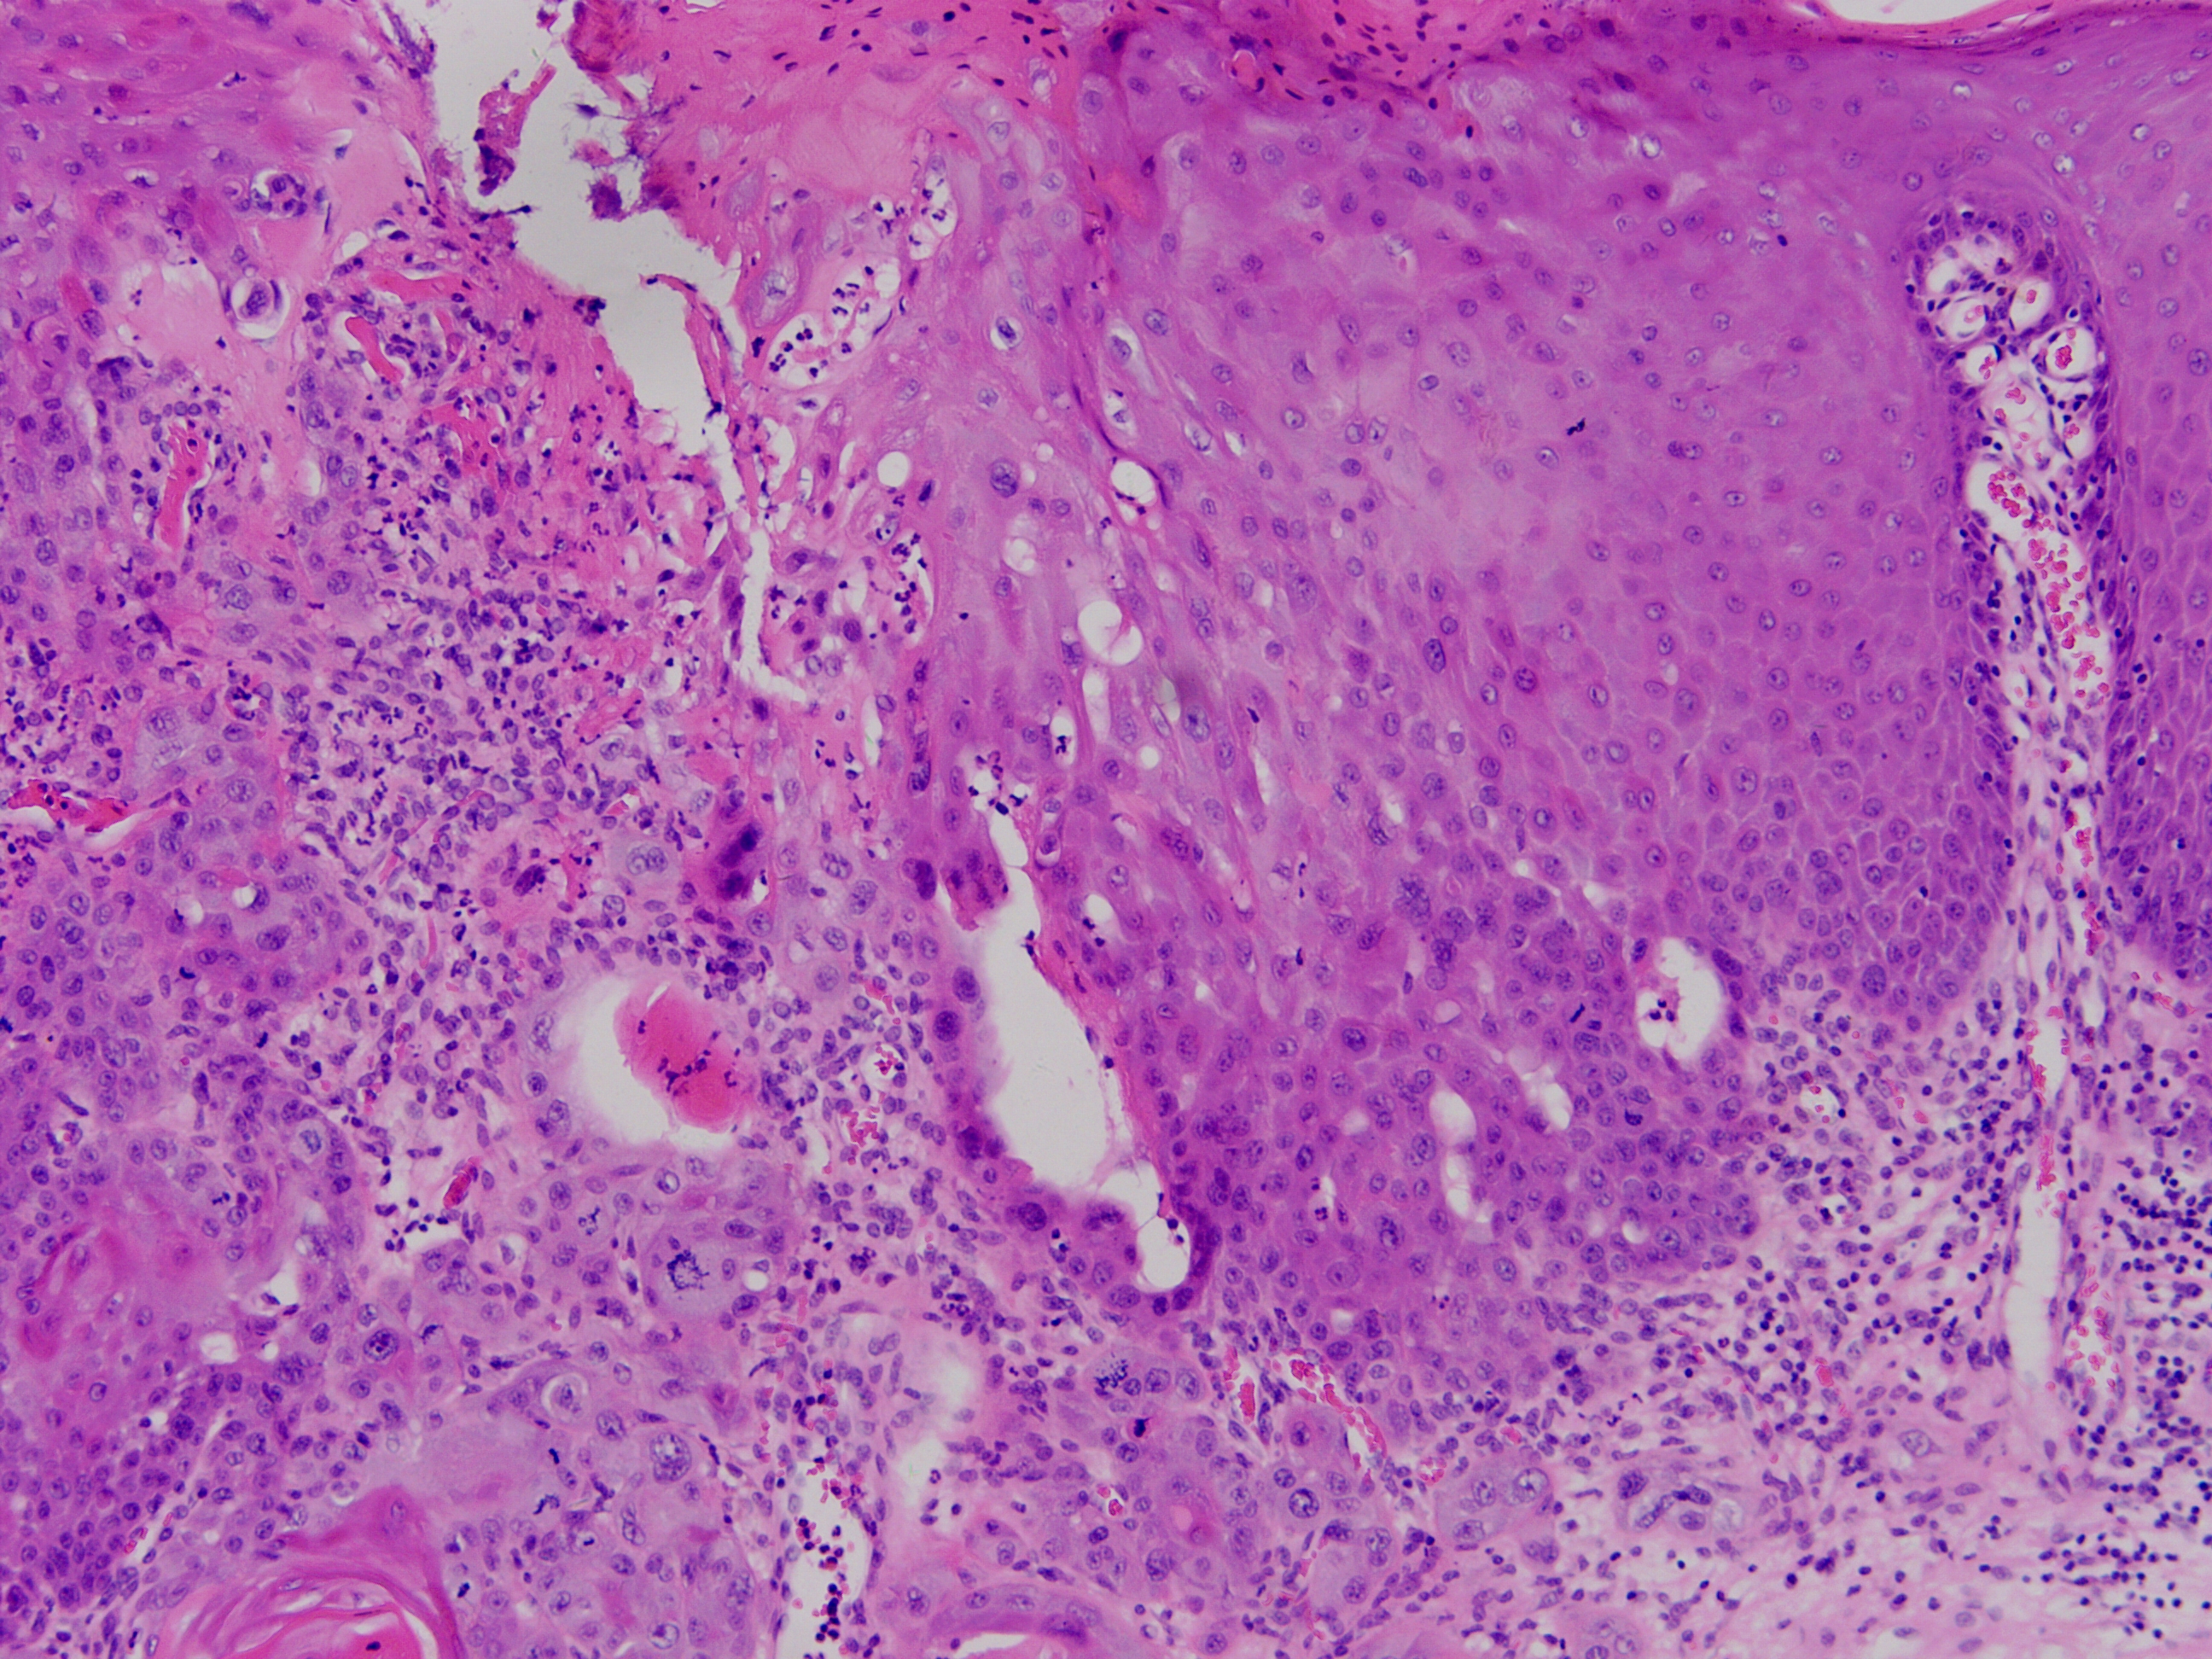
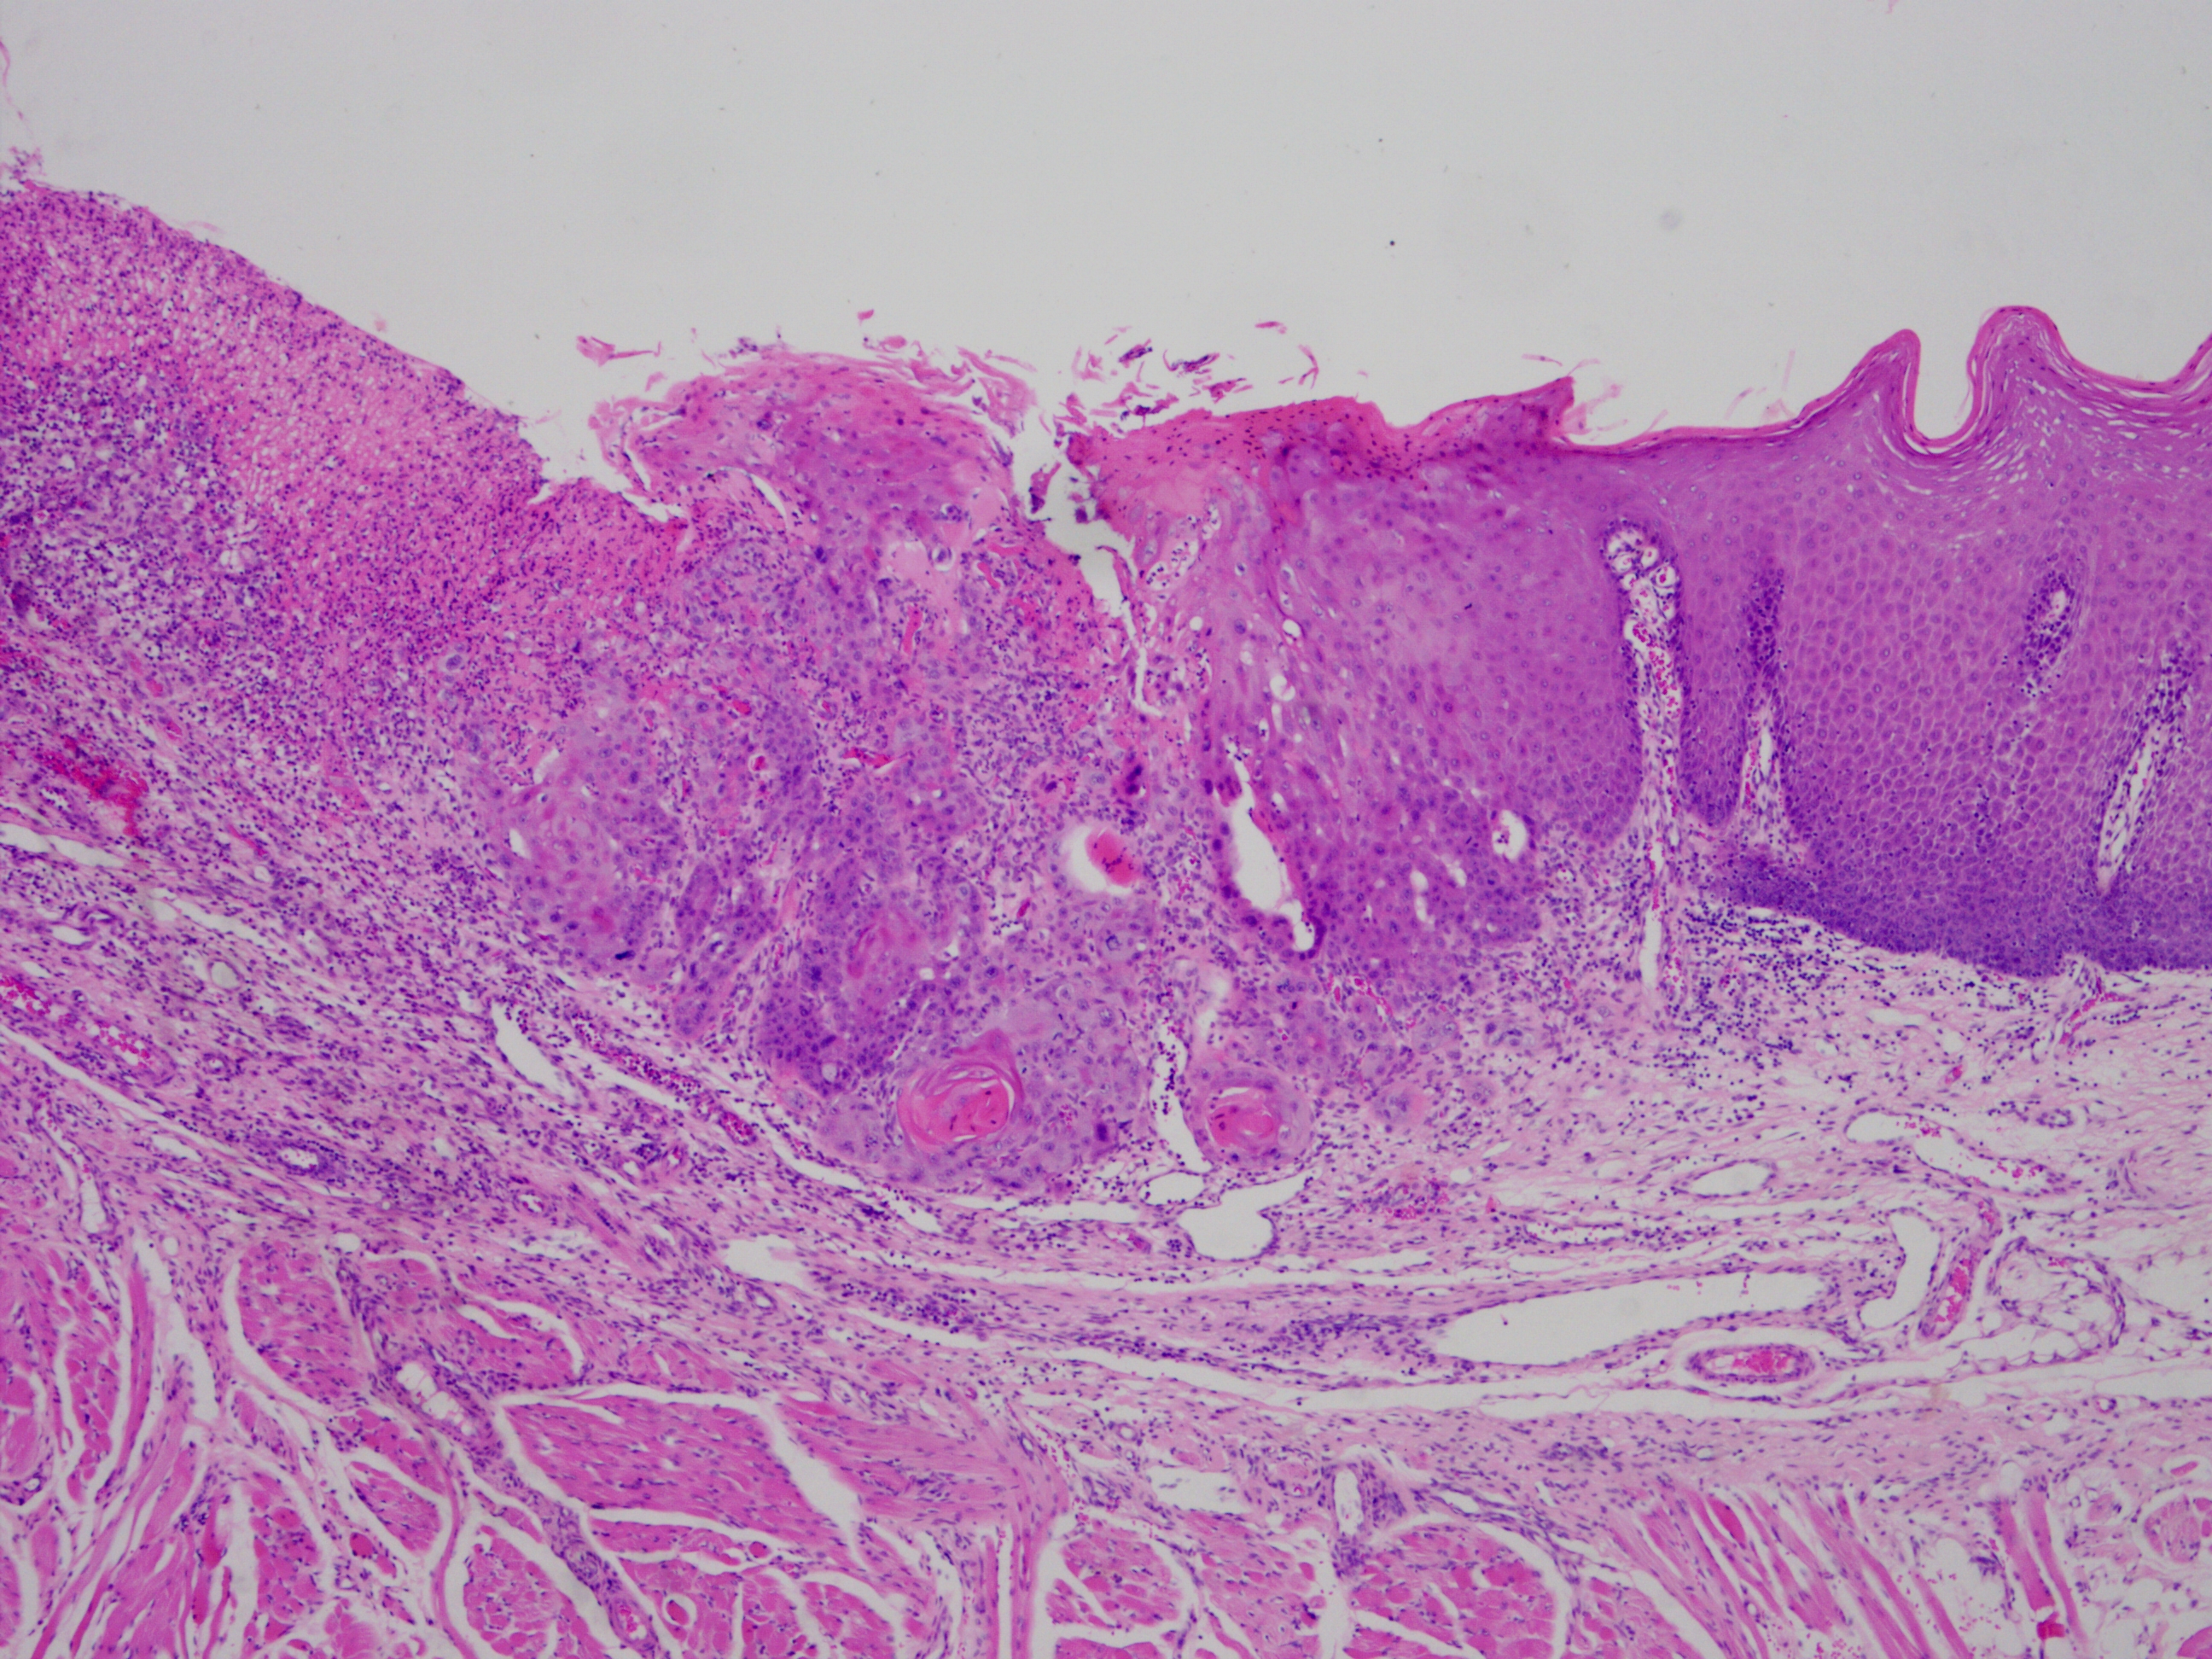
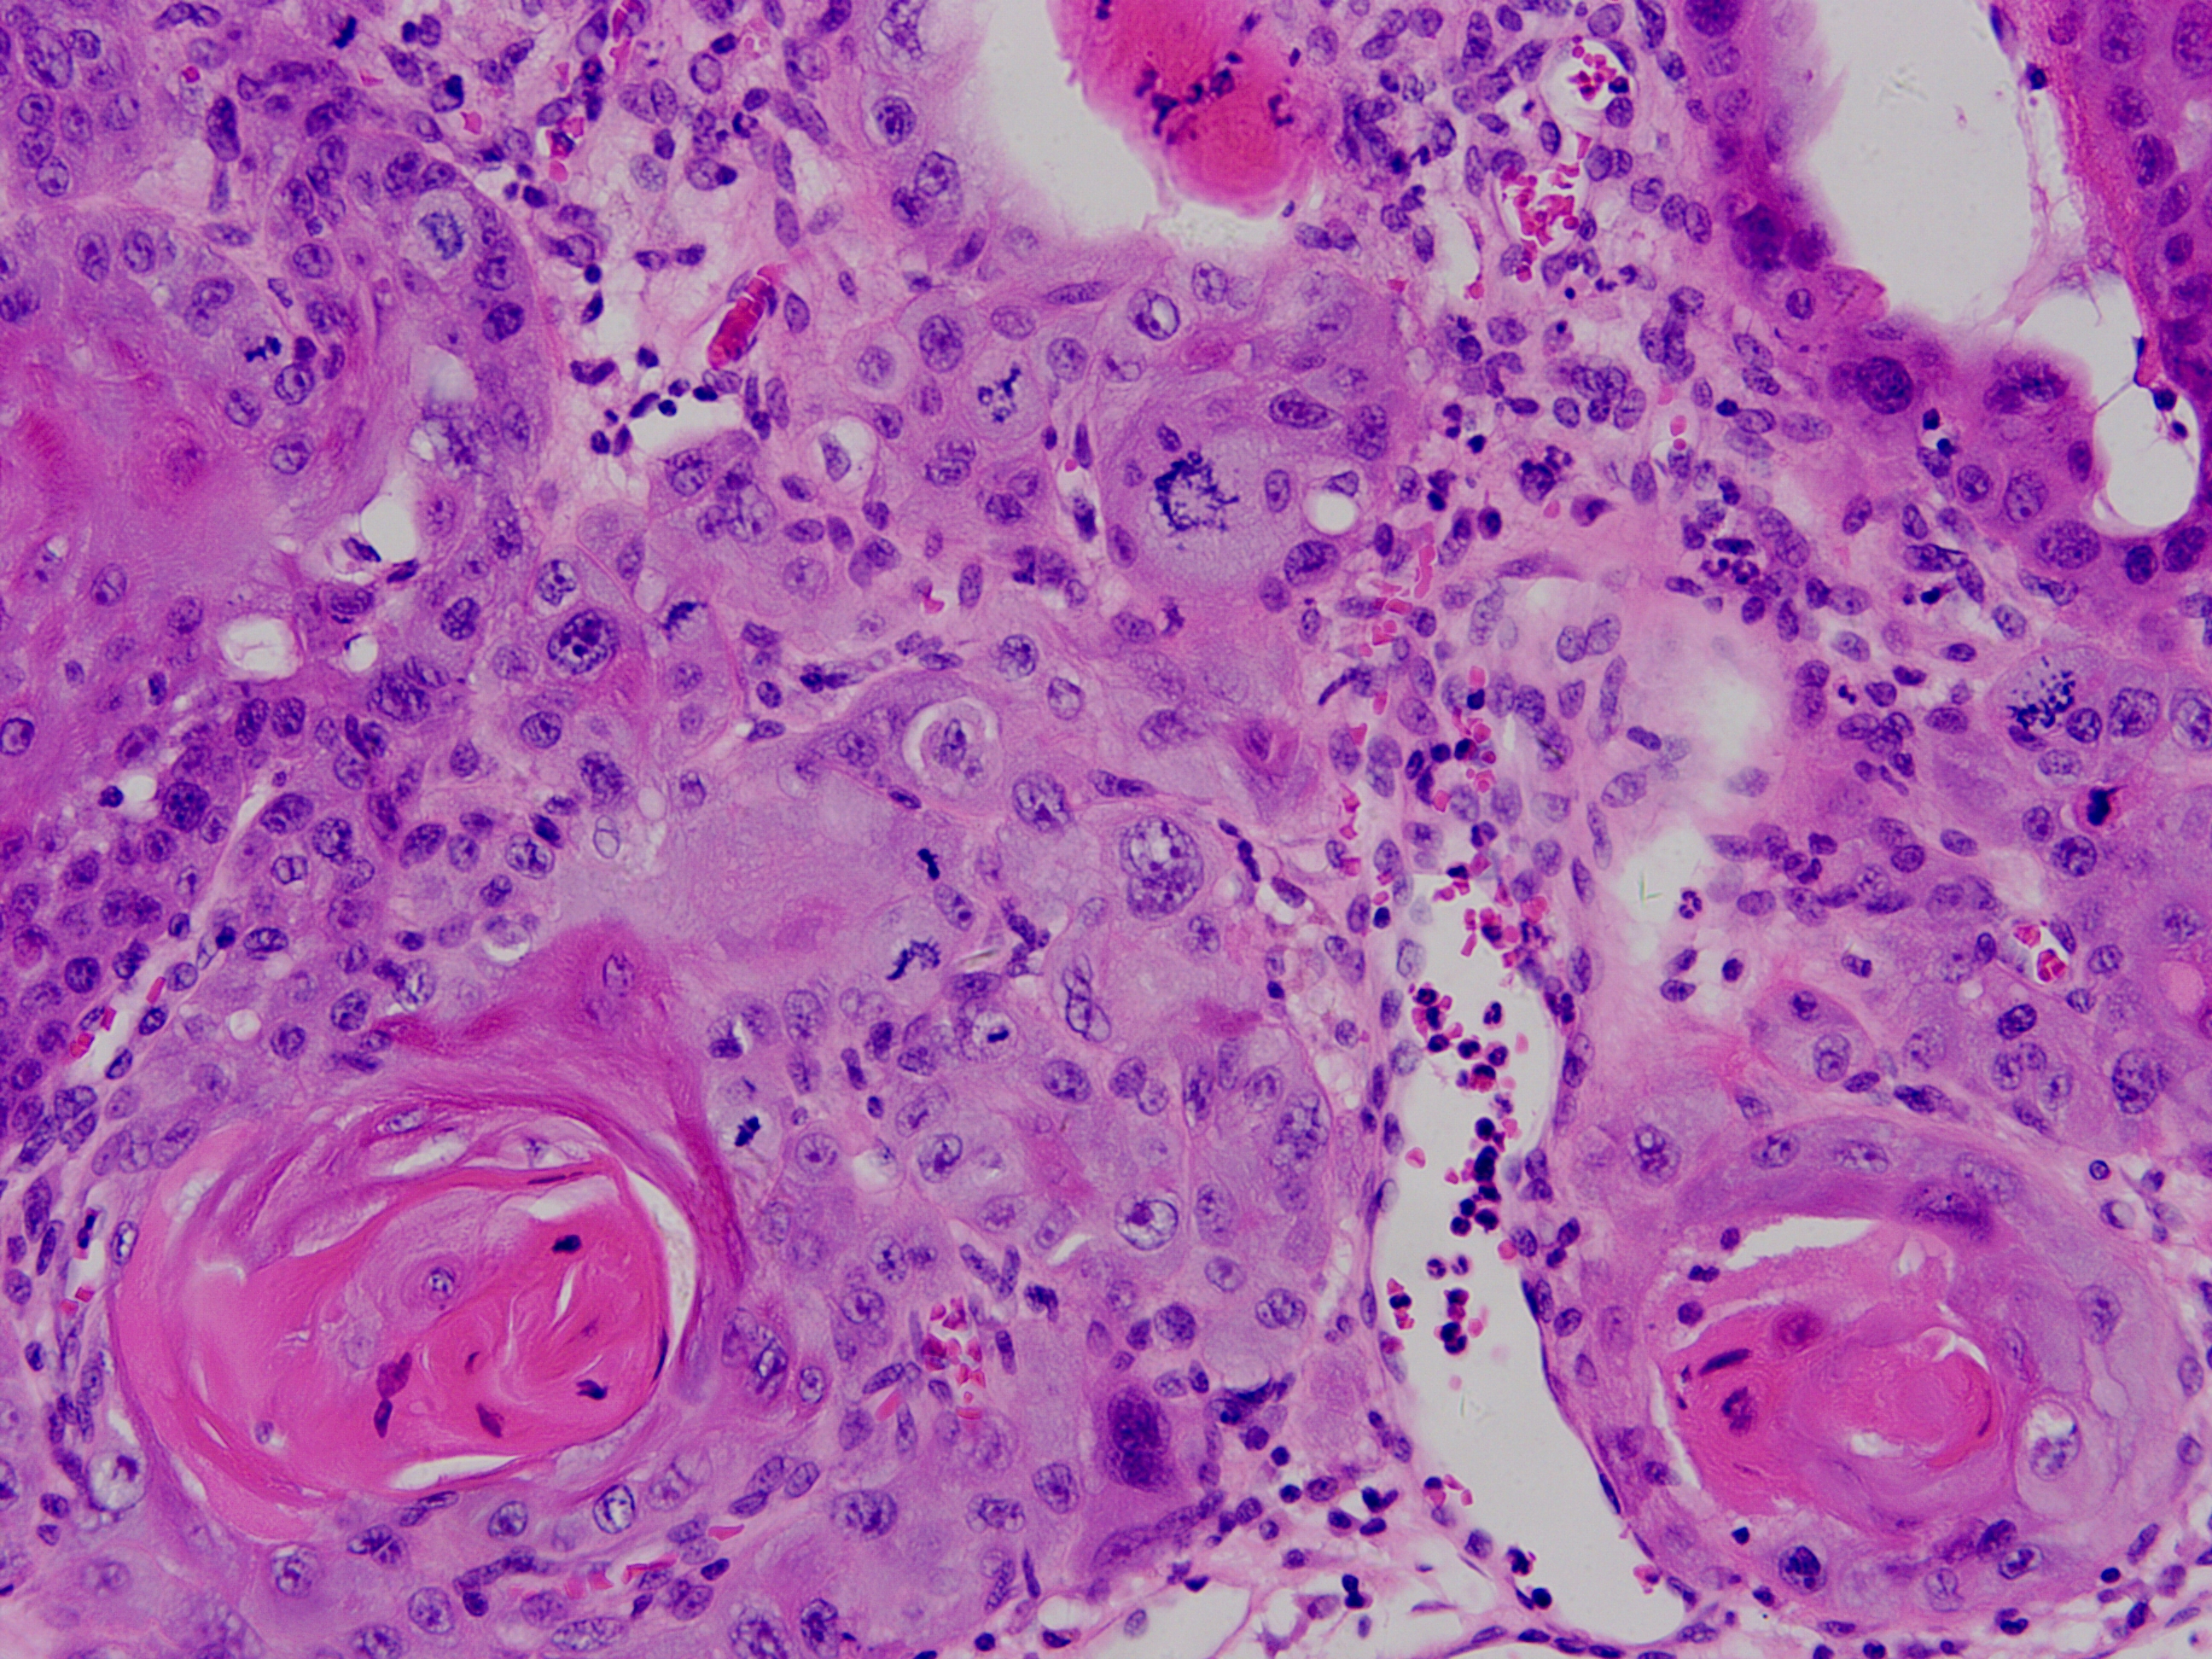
Hematoxylin and eosin section from the tongue, with the lesion photographed through the microscope at ×100, ×40 and ×200, in that order.
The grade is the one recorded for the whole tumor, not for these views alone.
The tumor was diagnosed as squamous cell carcinoma (SCC), well differentiated.